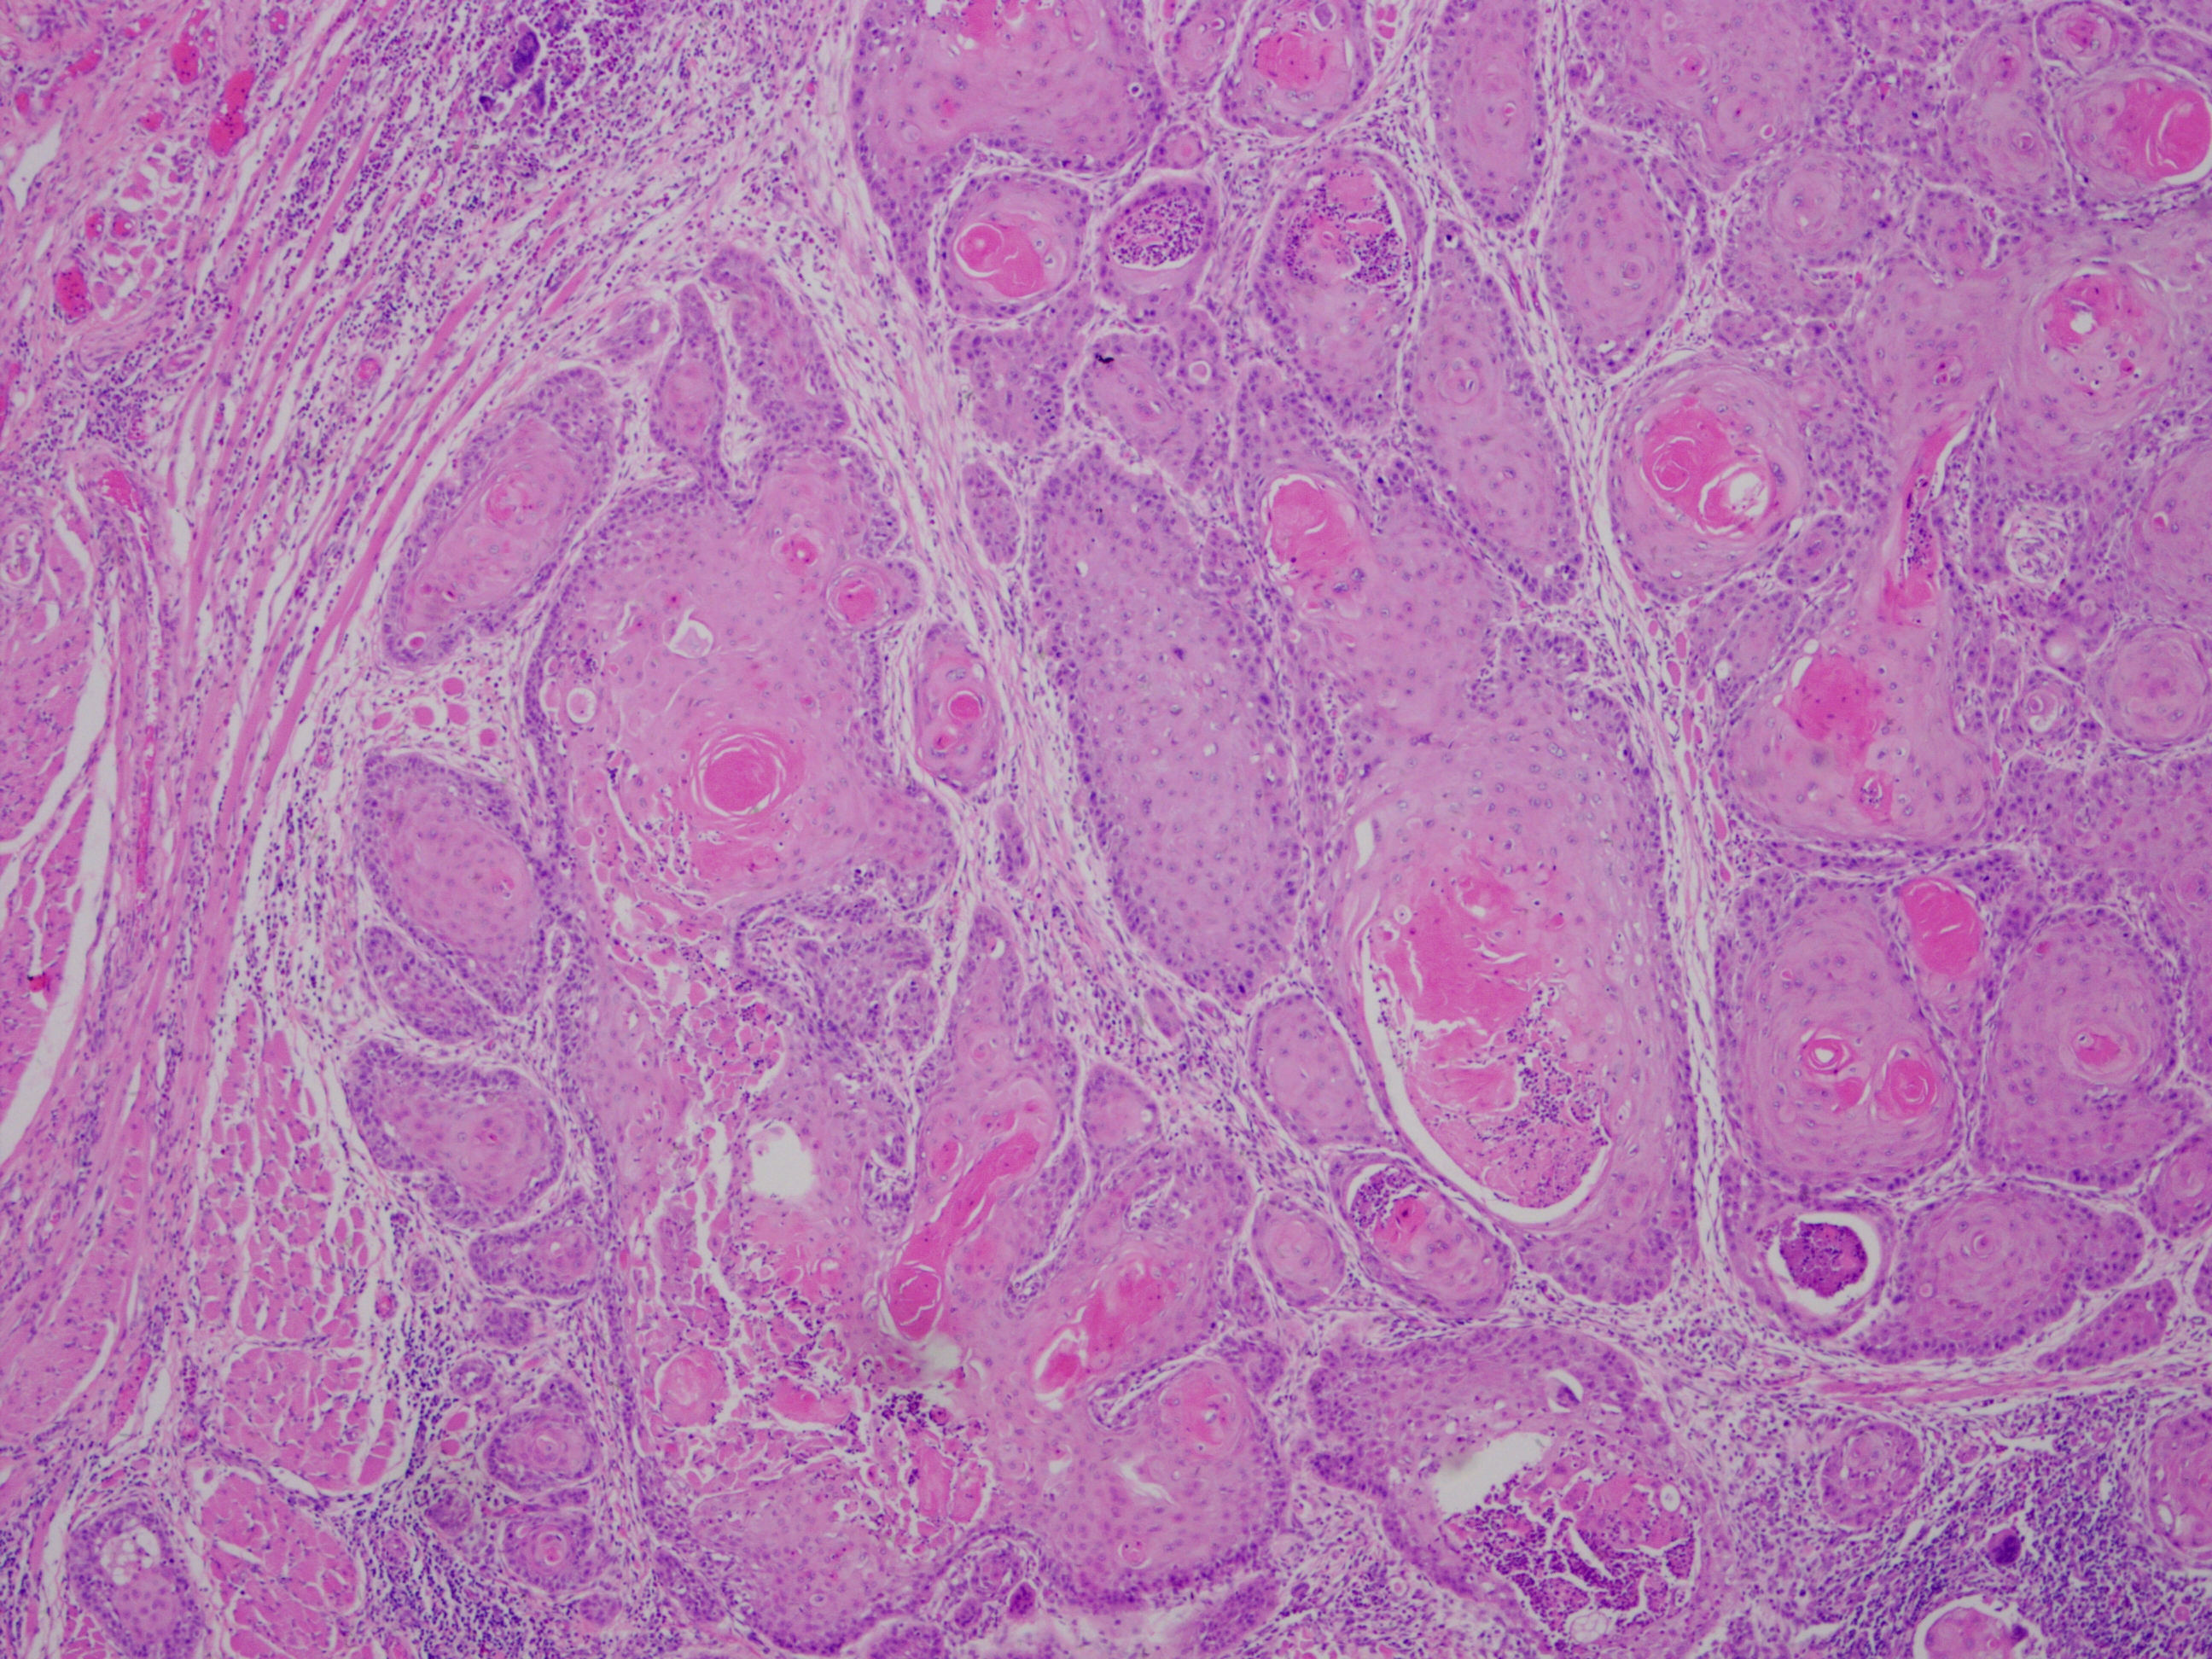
(H&E, 4x objective)
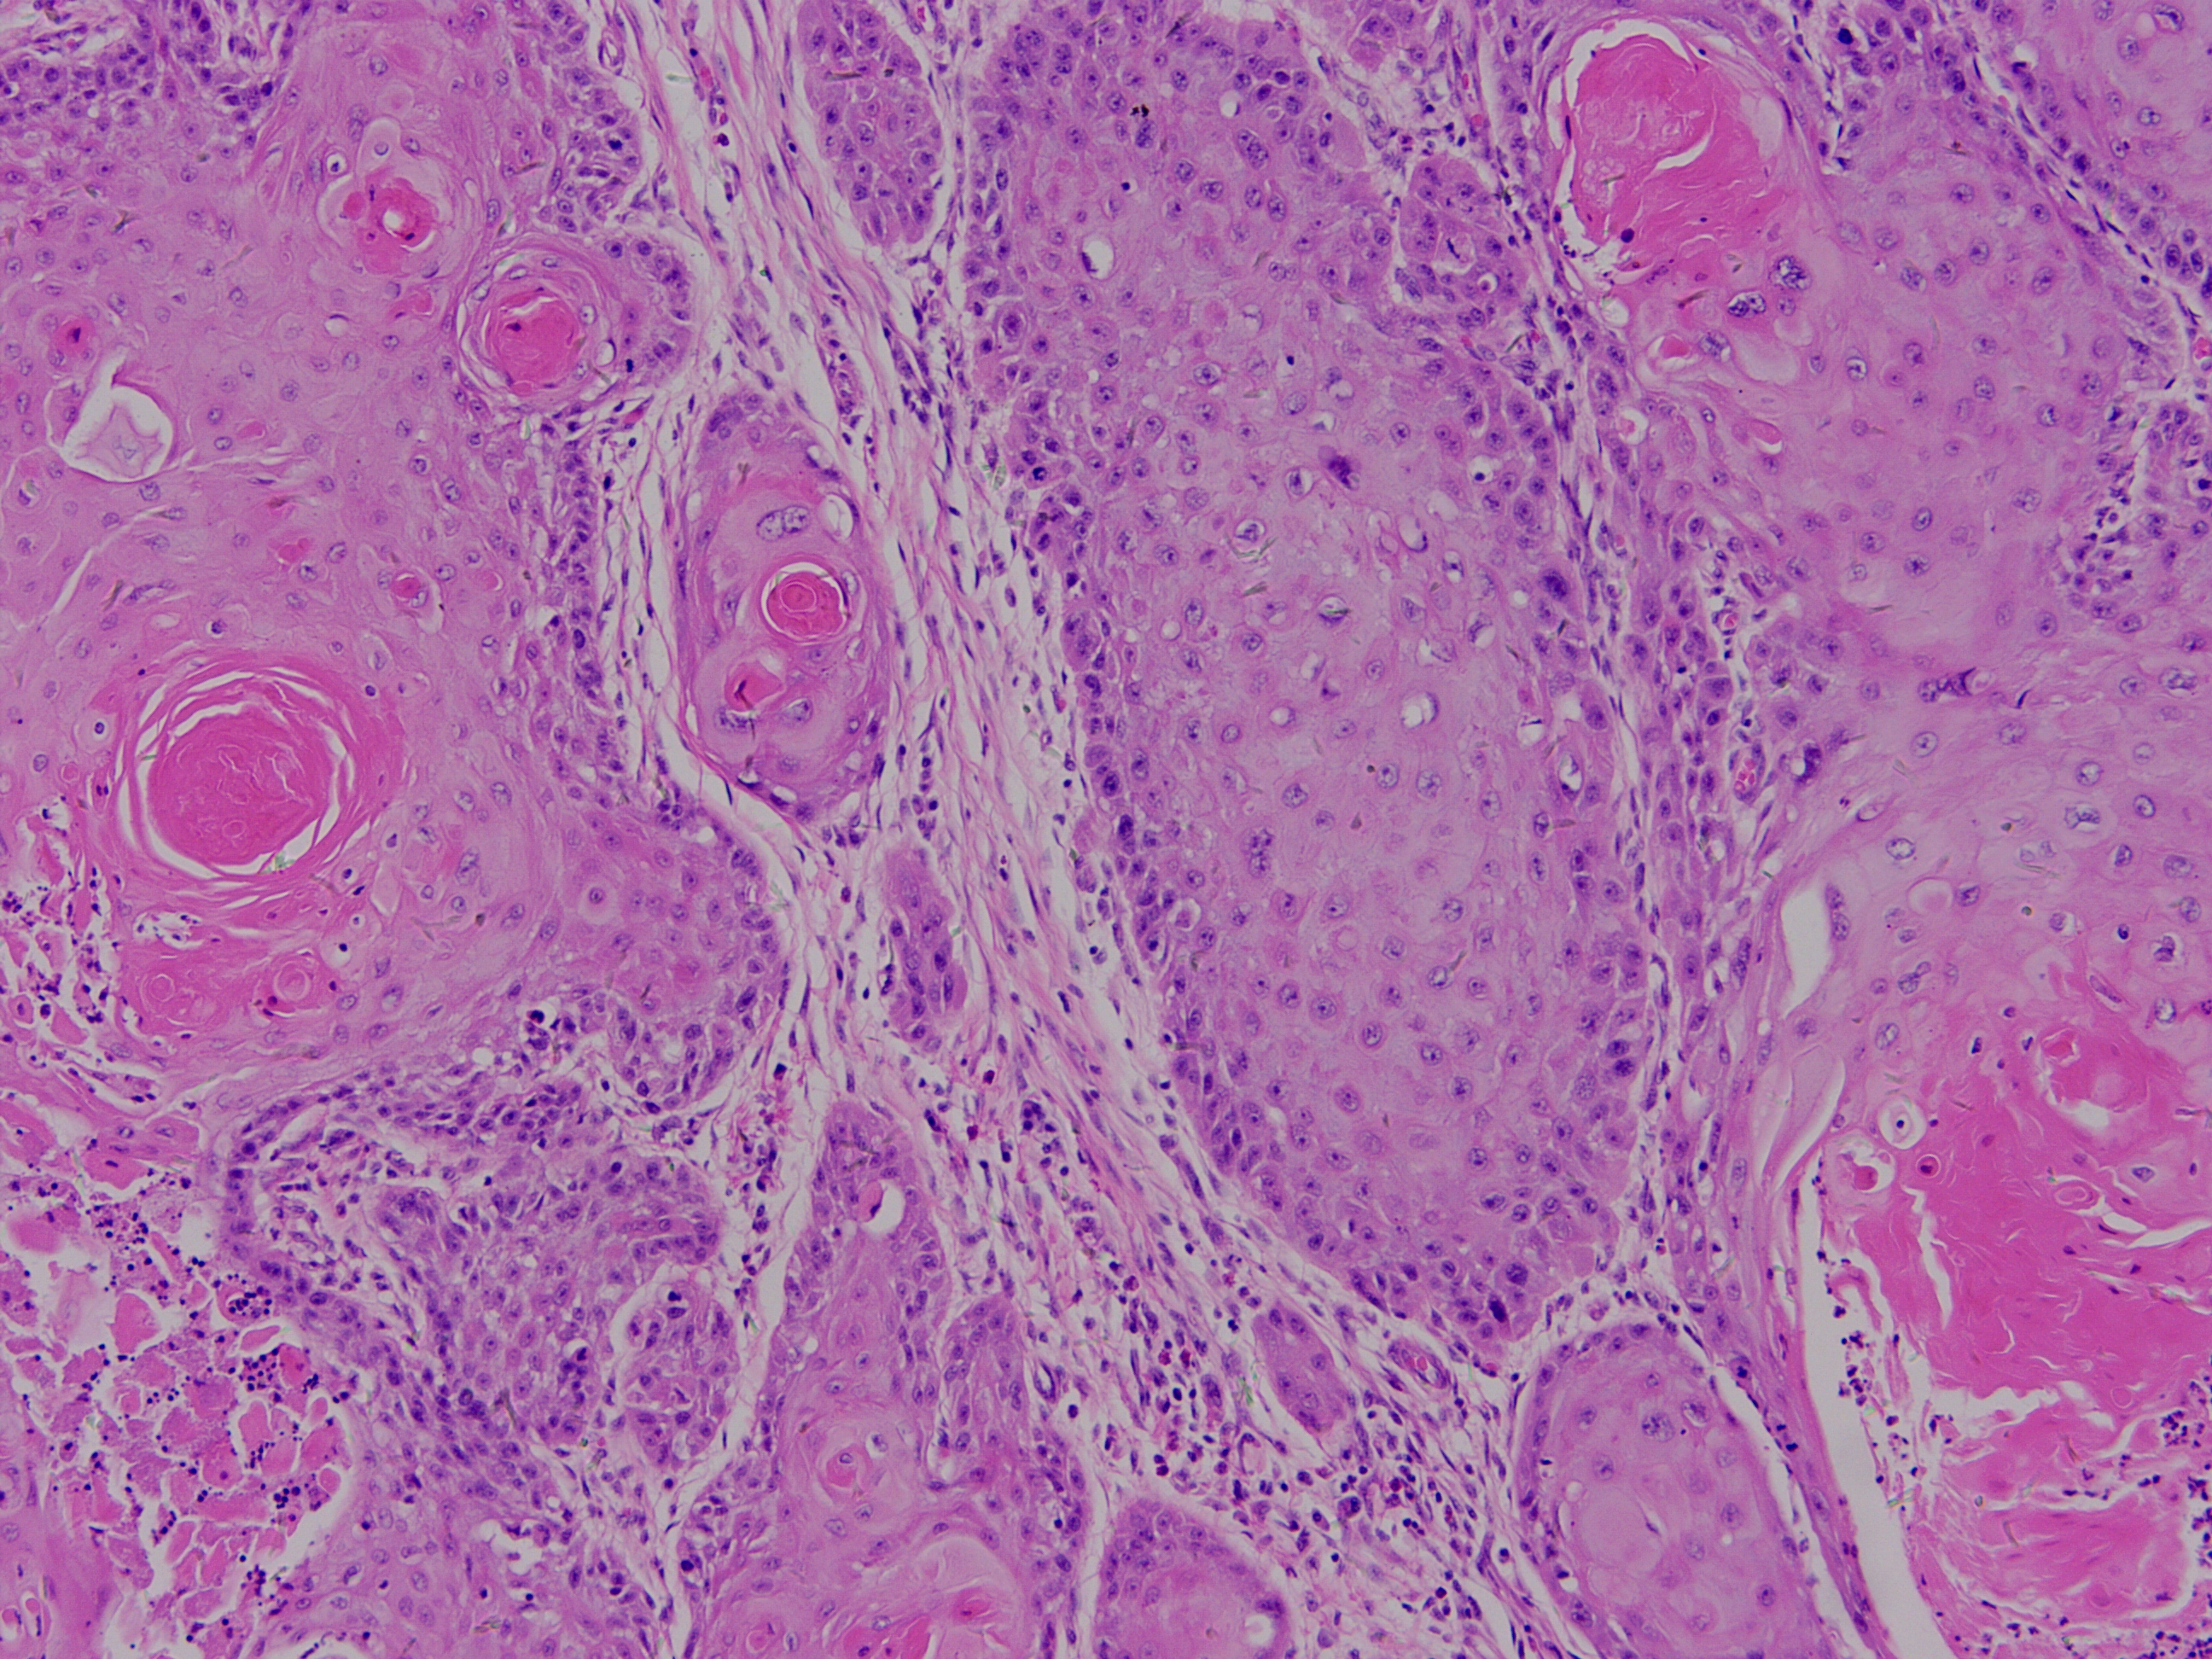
(H&E, 10x objective)
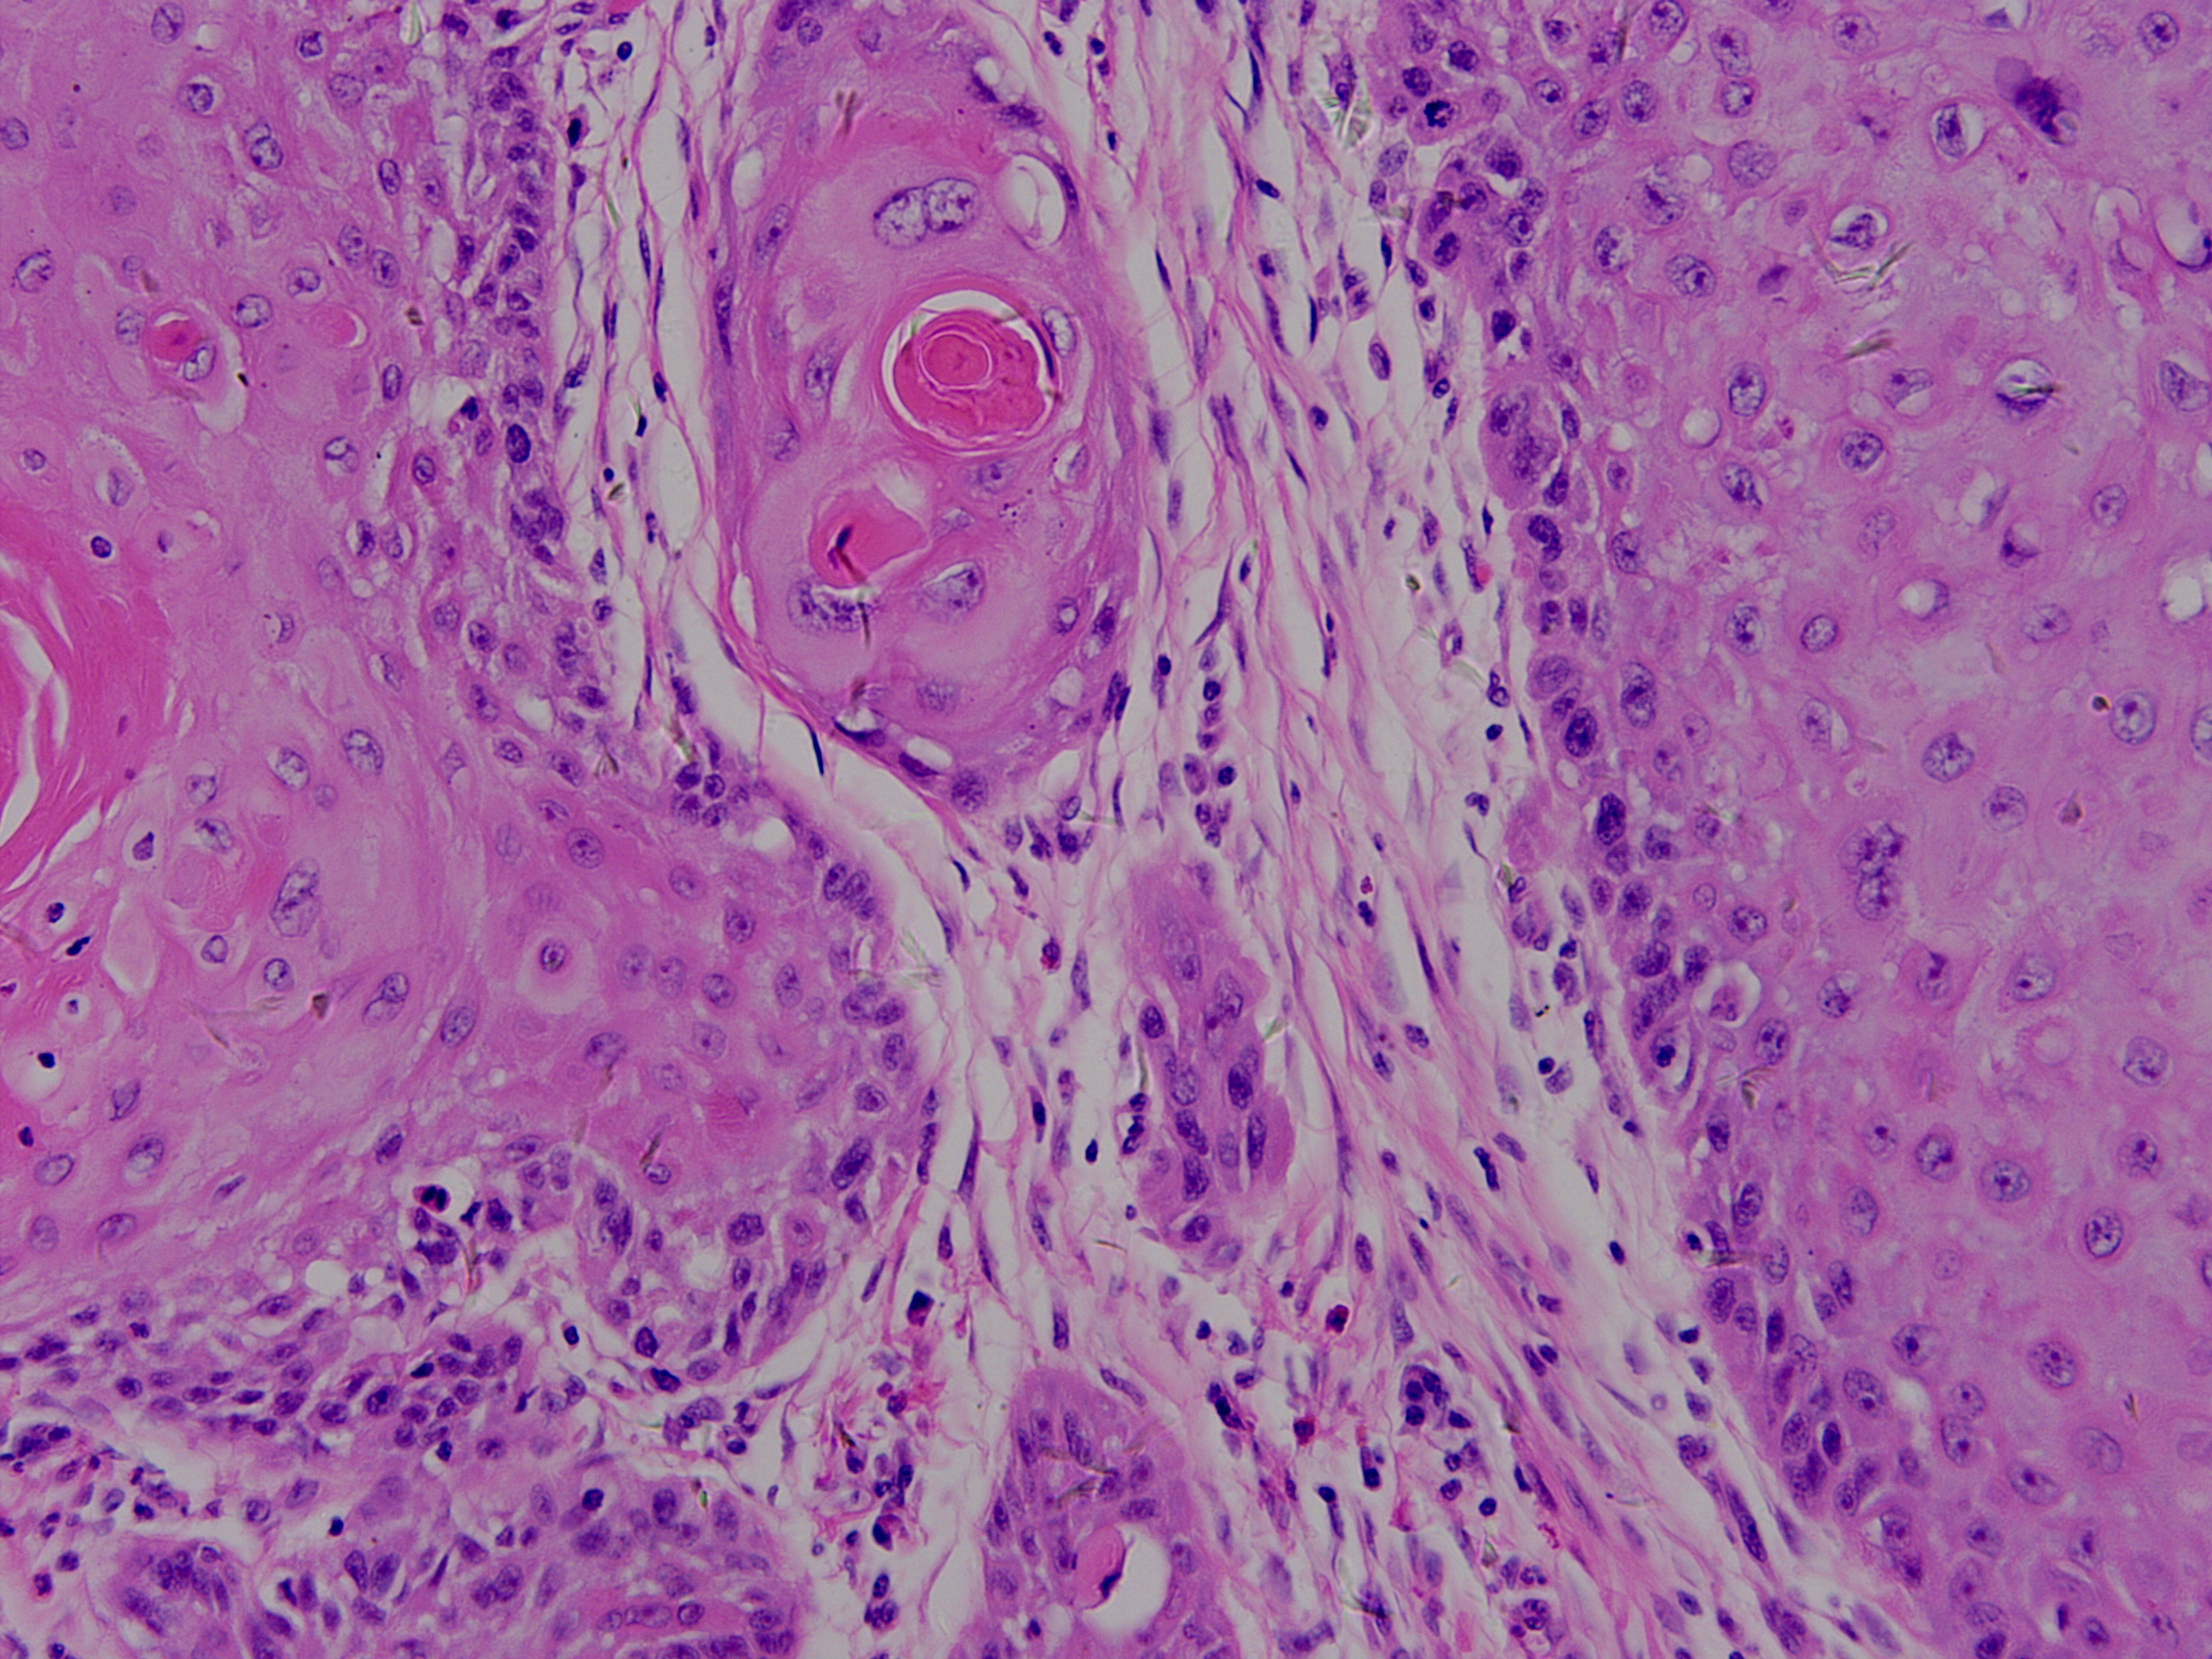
(H&E, 20x objective)
Light microscopy, hematoxylin and eosin stain, tissue from the tongue. In view is the center of the lesion.
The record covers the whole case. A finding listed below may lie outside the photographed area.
The patient's tumor was reported as well differentiated oral squamous cell carcinoma. The record does not list vascular invasion, perineural invasion or lymph node metastasis. The record gives the resection margin as negative.